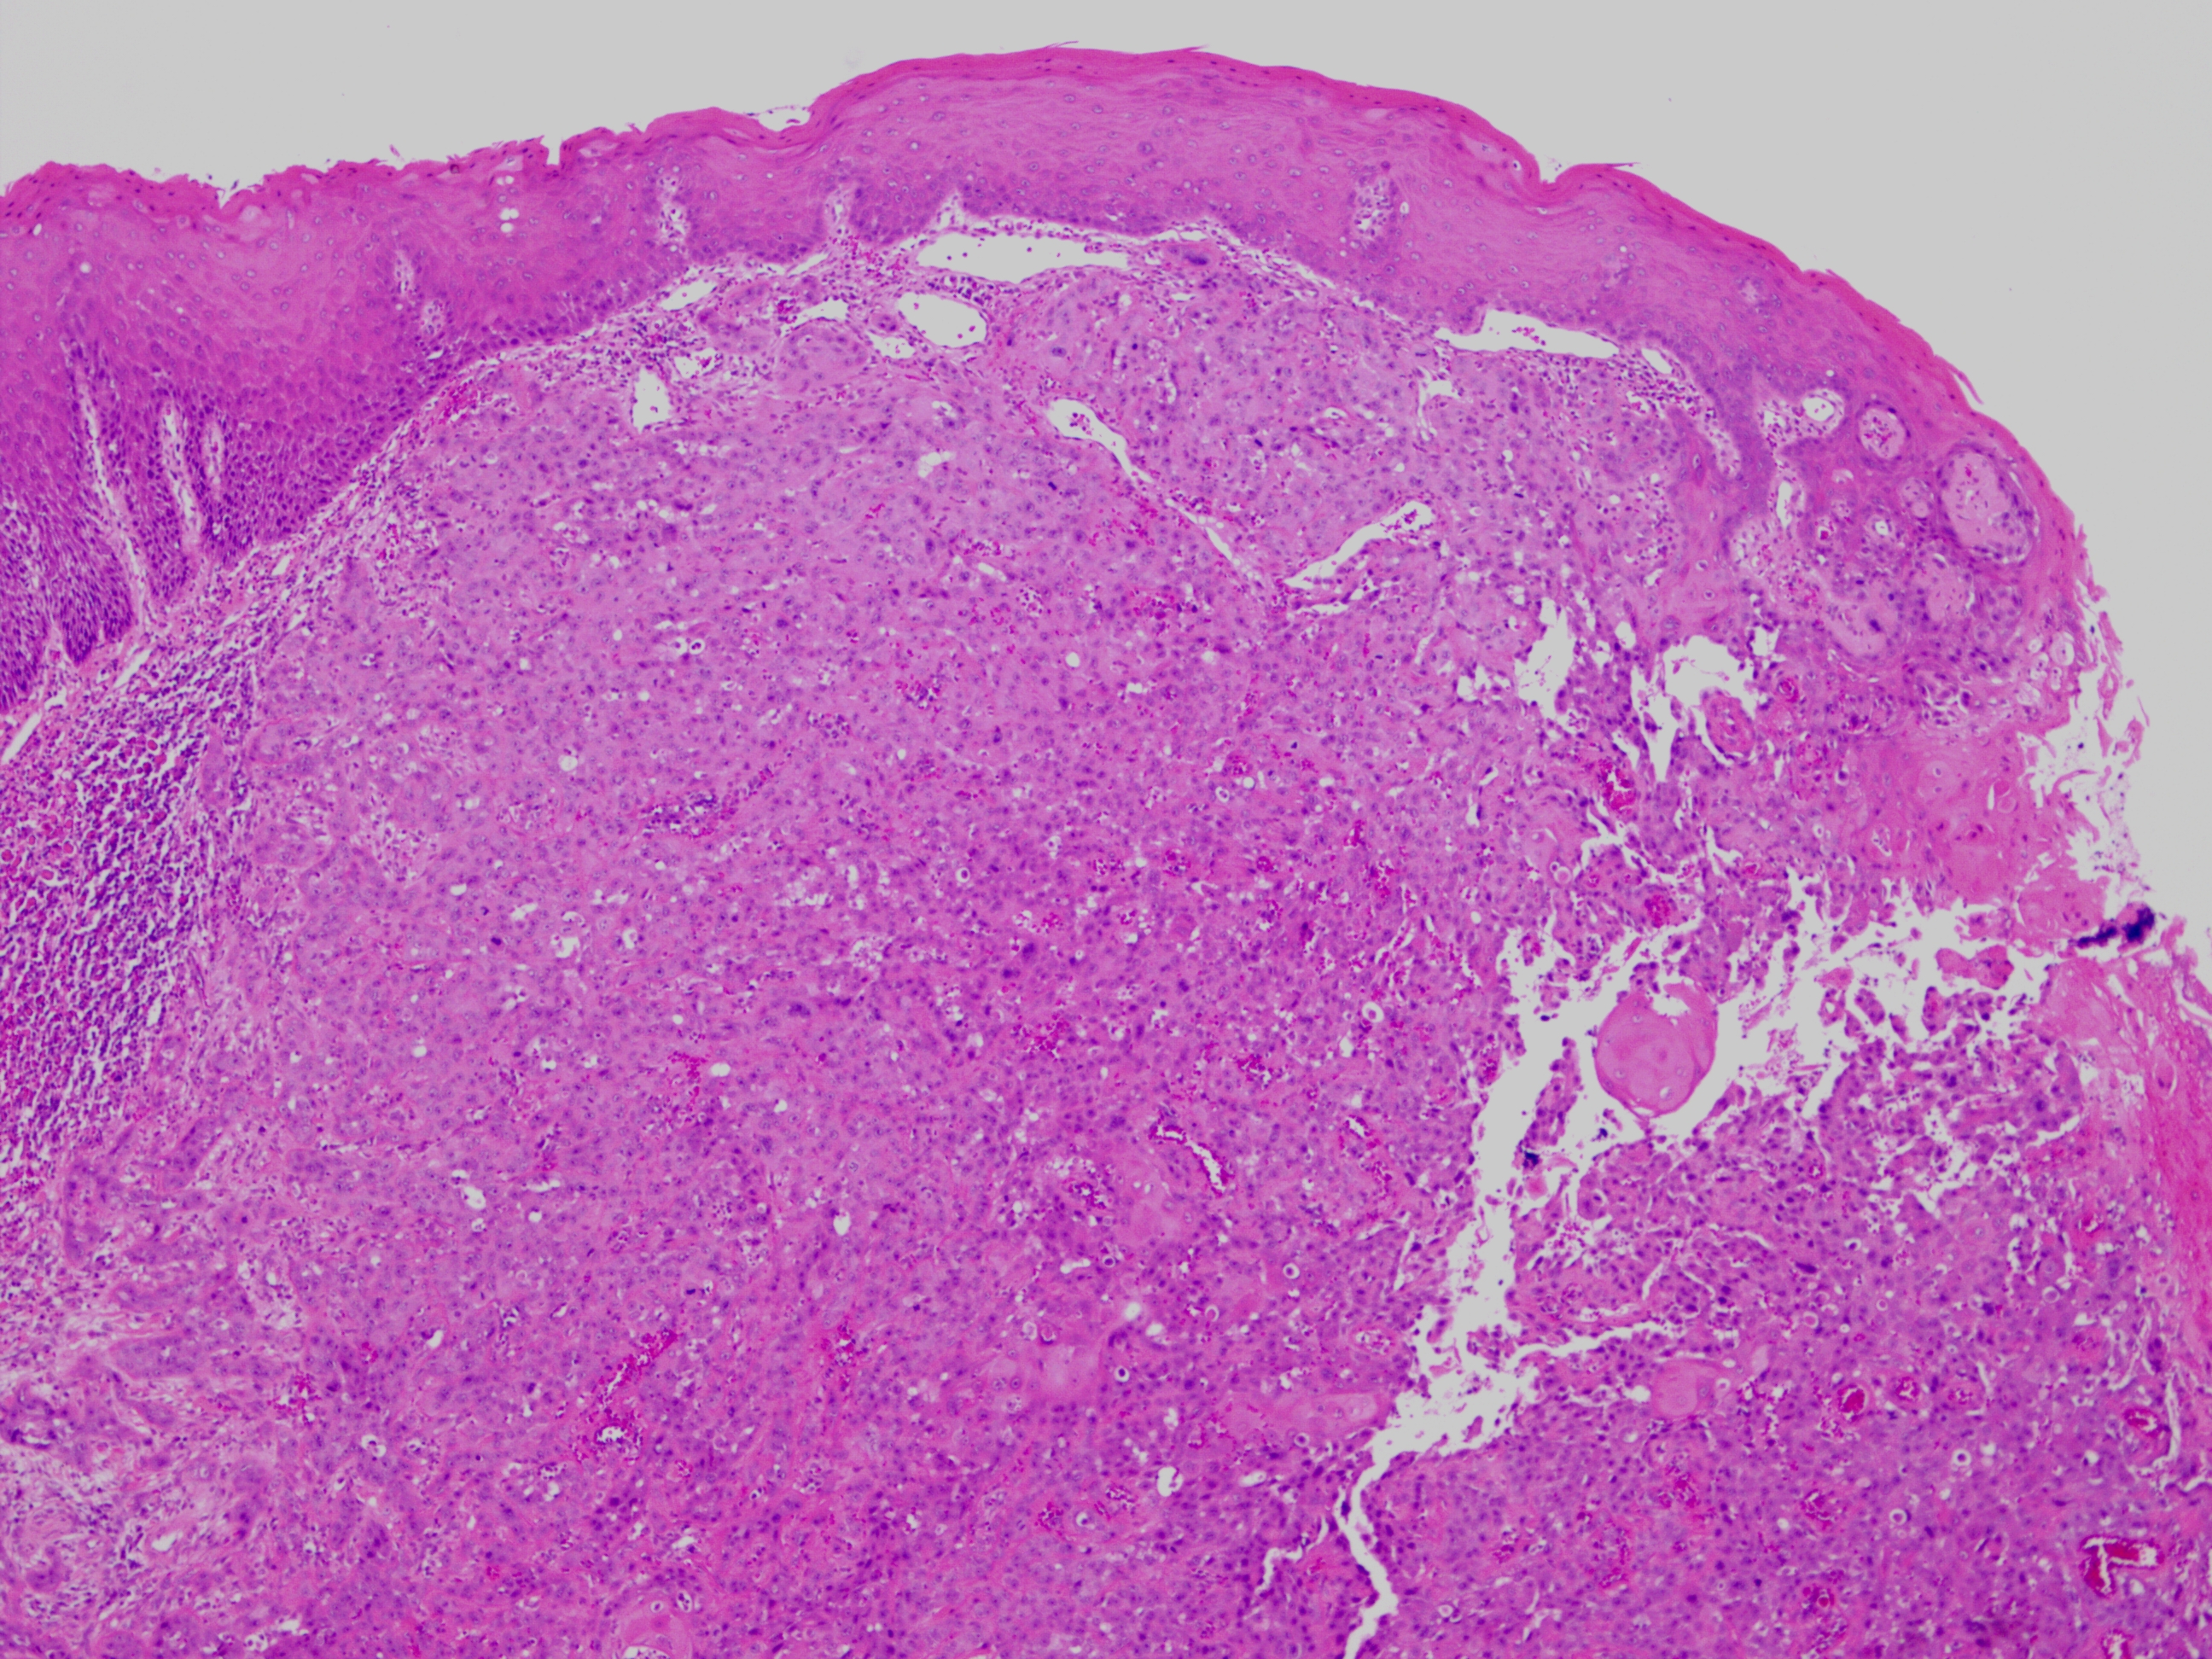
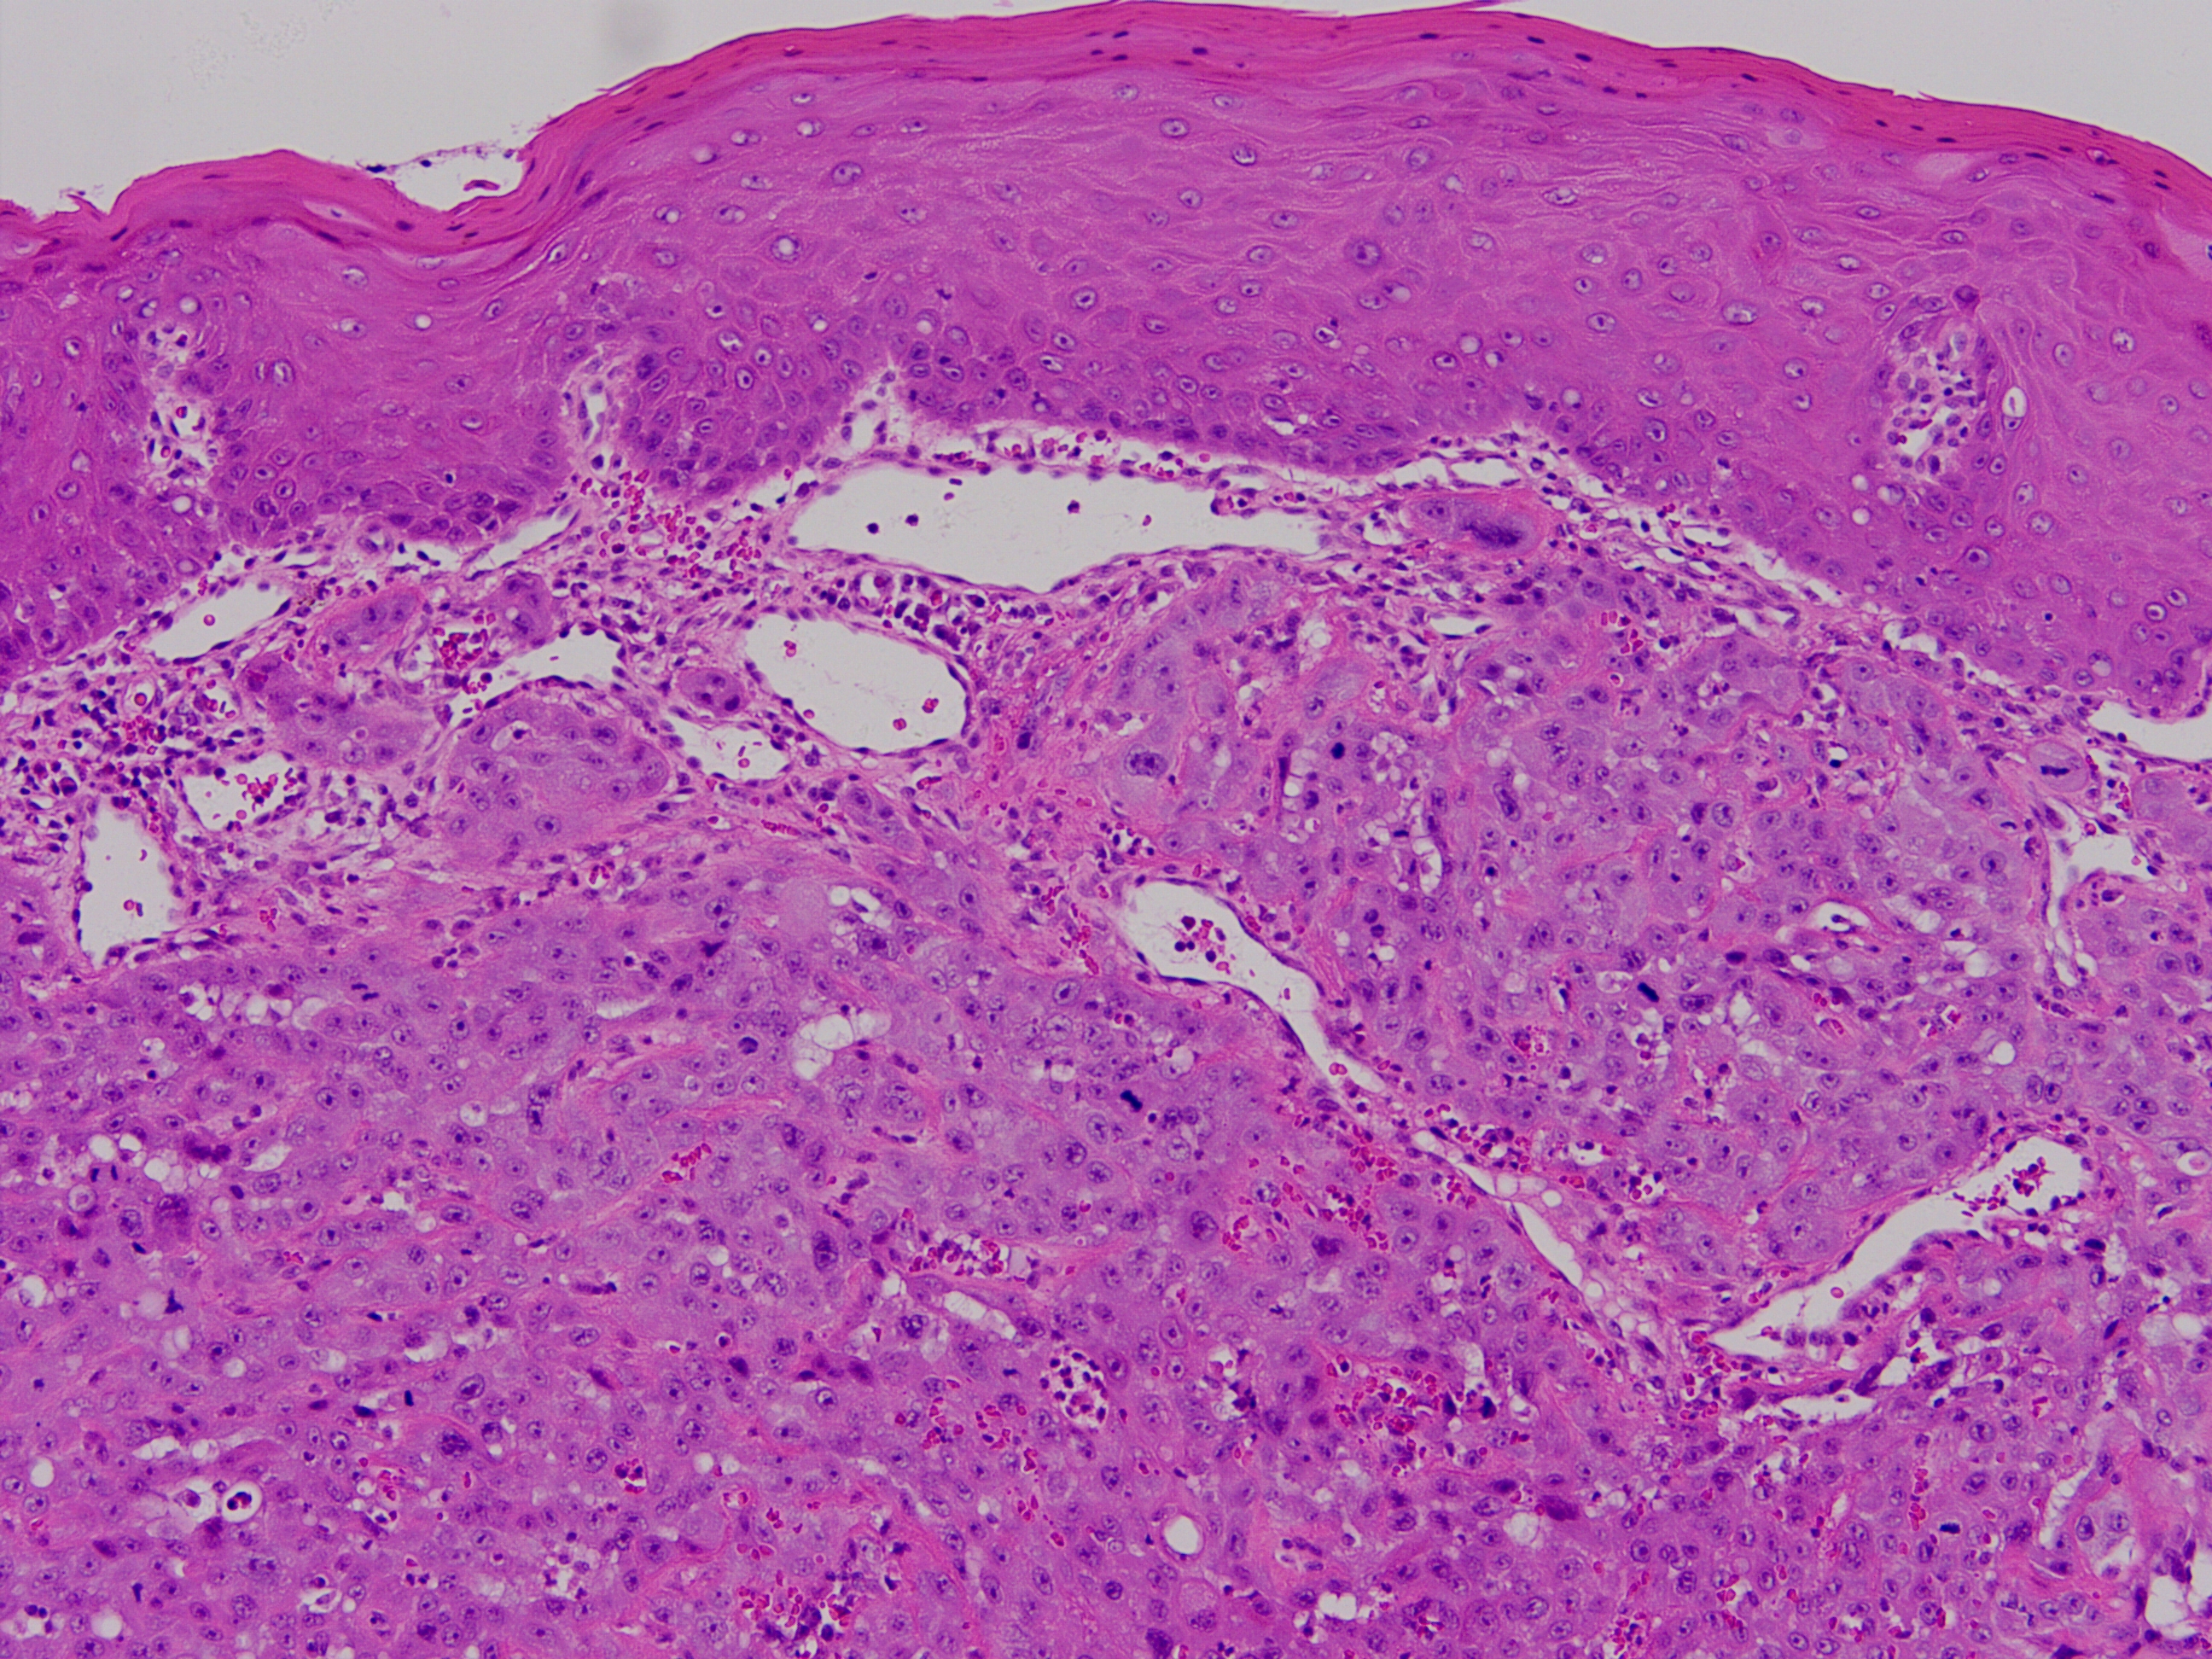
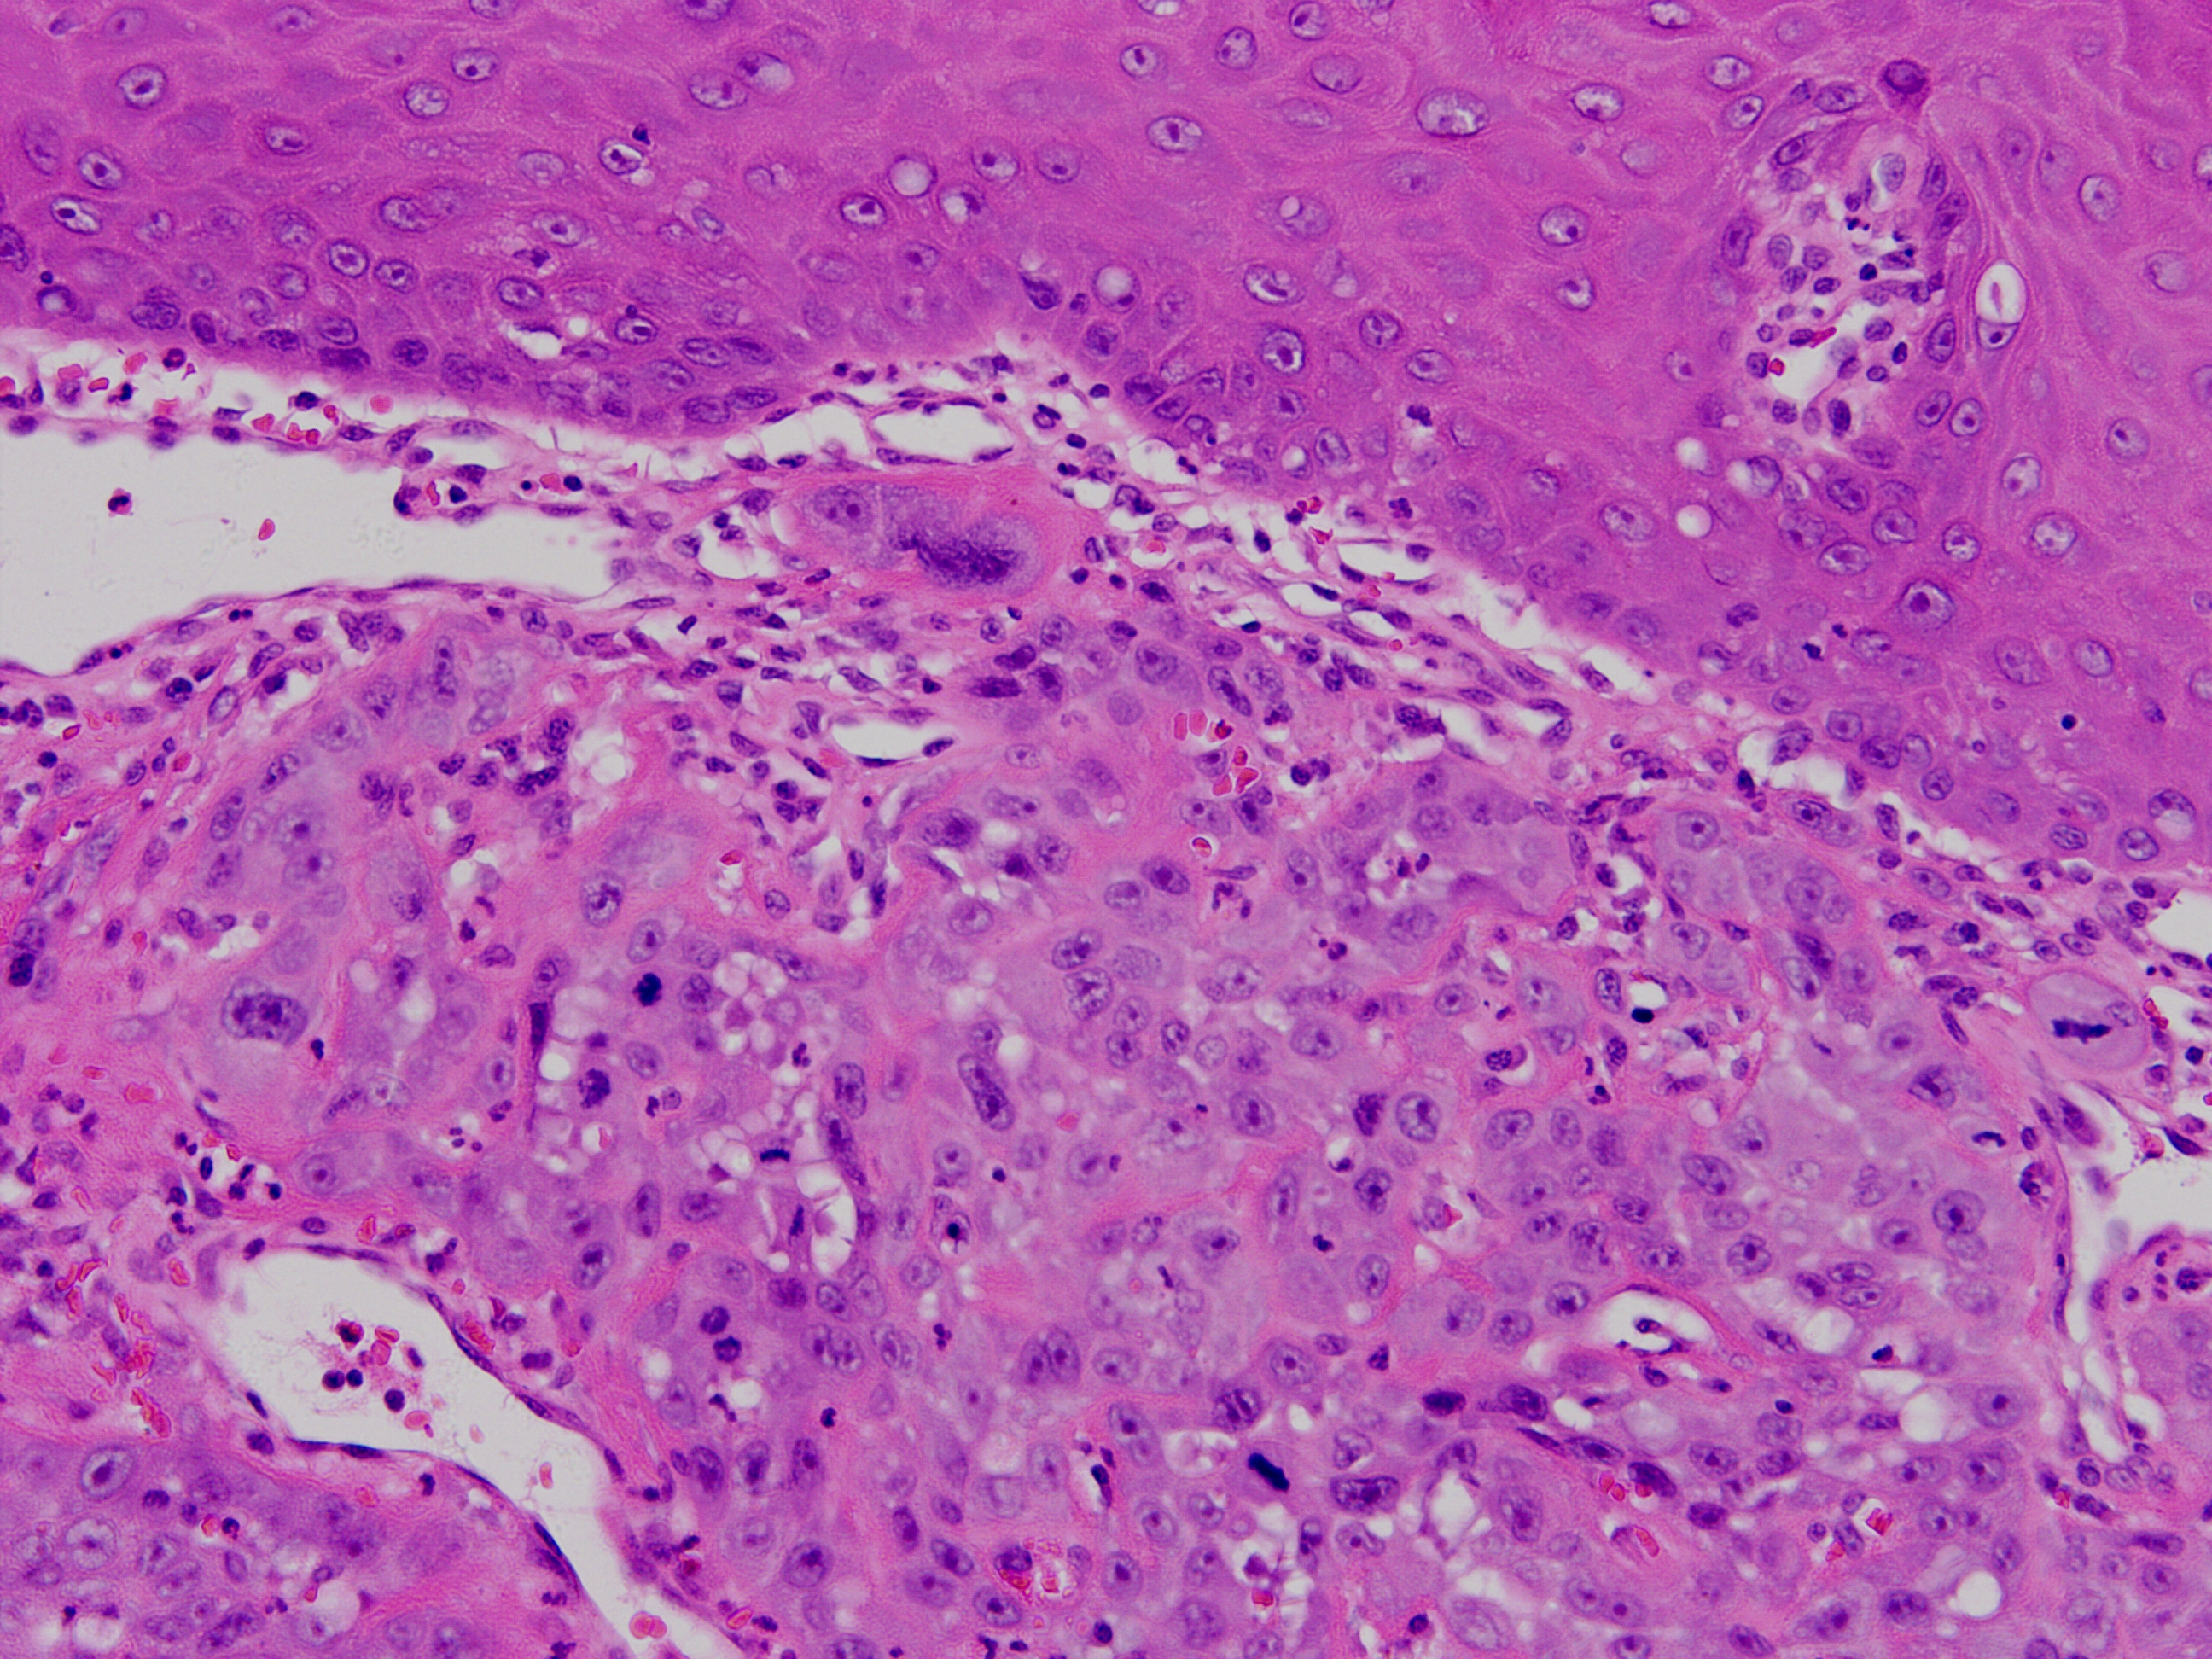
Hematoxylin and eosin section from the inner cheek, with the lesion photographed through the microscope at ×40, ×100 and ×200, in that order.
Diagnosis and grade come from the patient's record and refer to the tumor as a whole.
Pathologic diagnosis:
Moderately differentiated squamous cell carcinoma (G2).